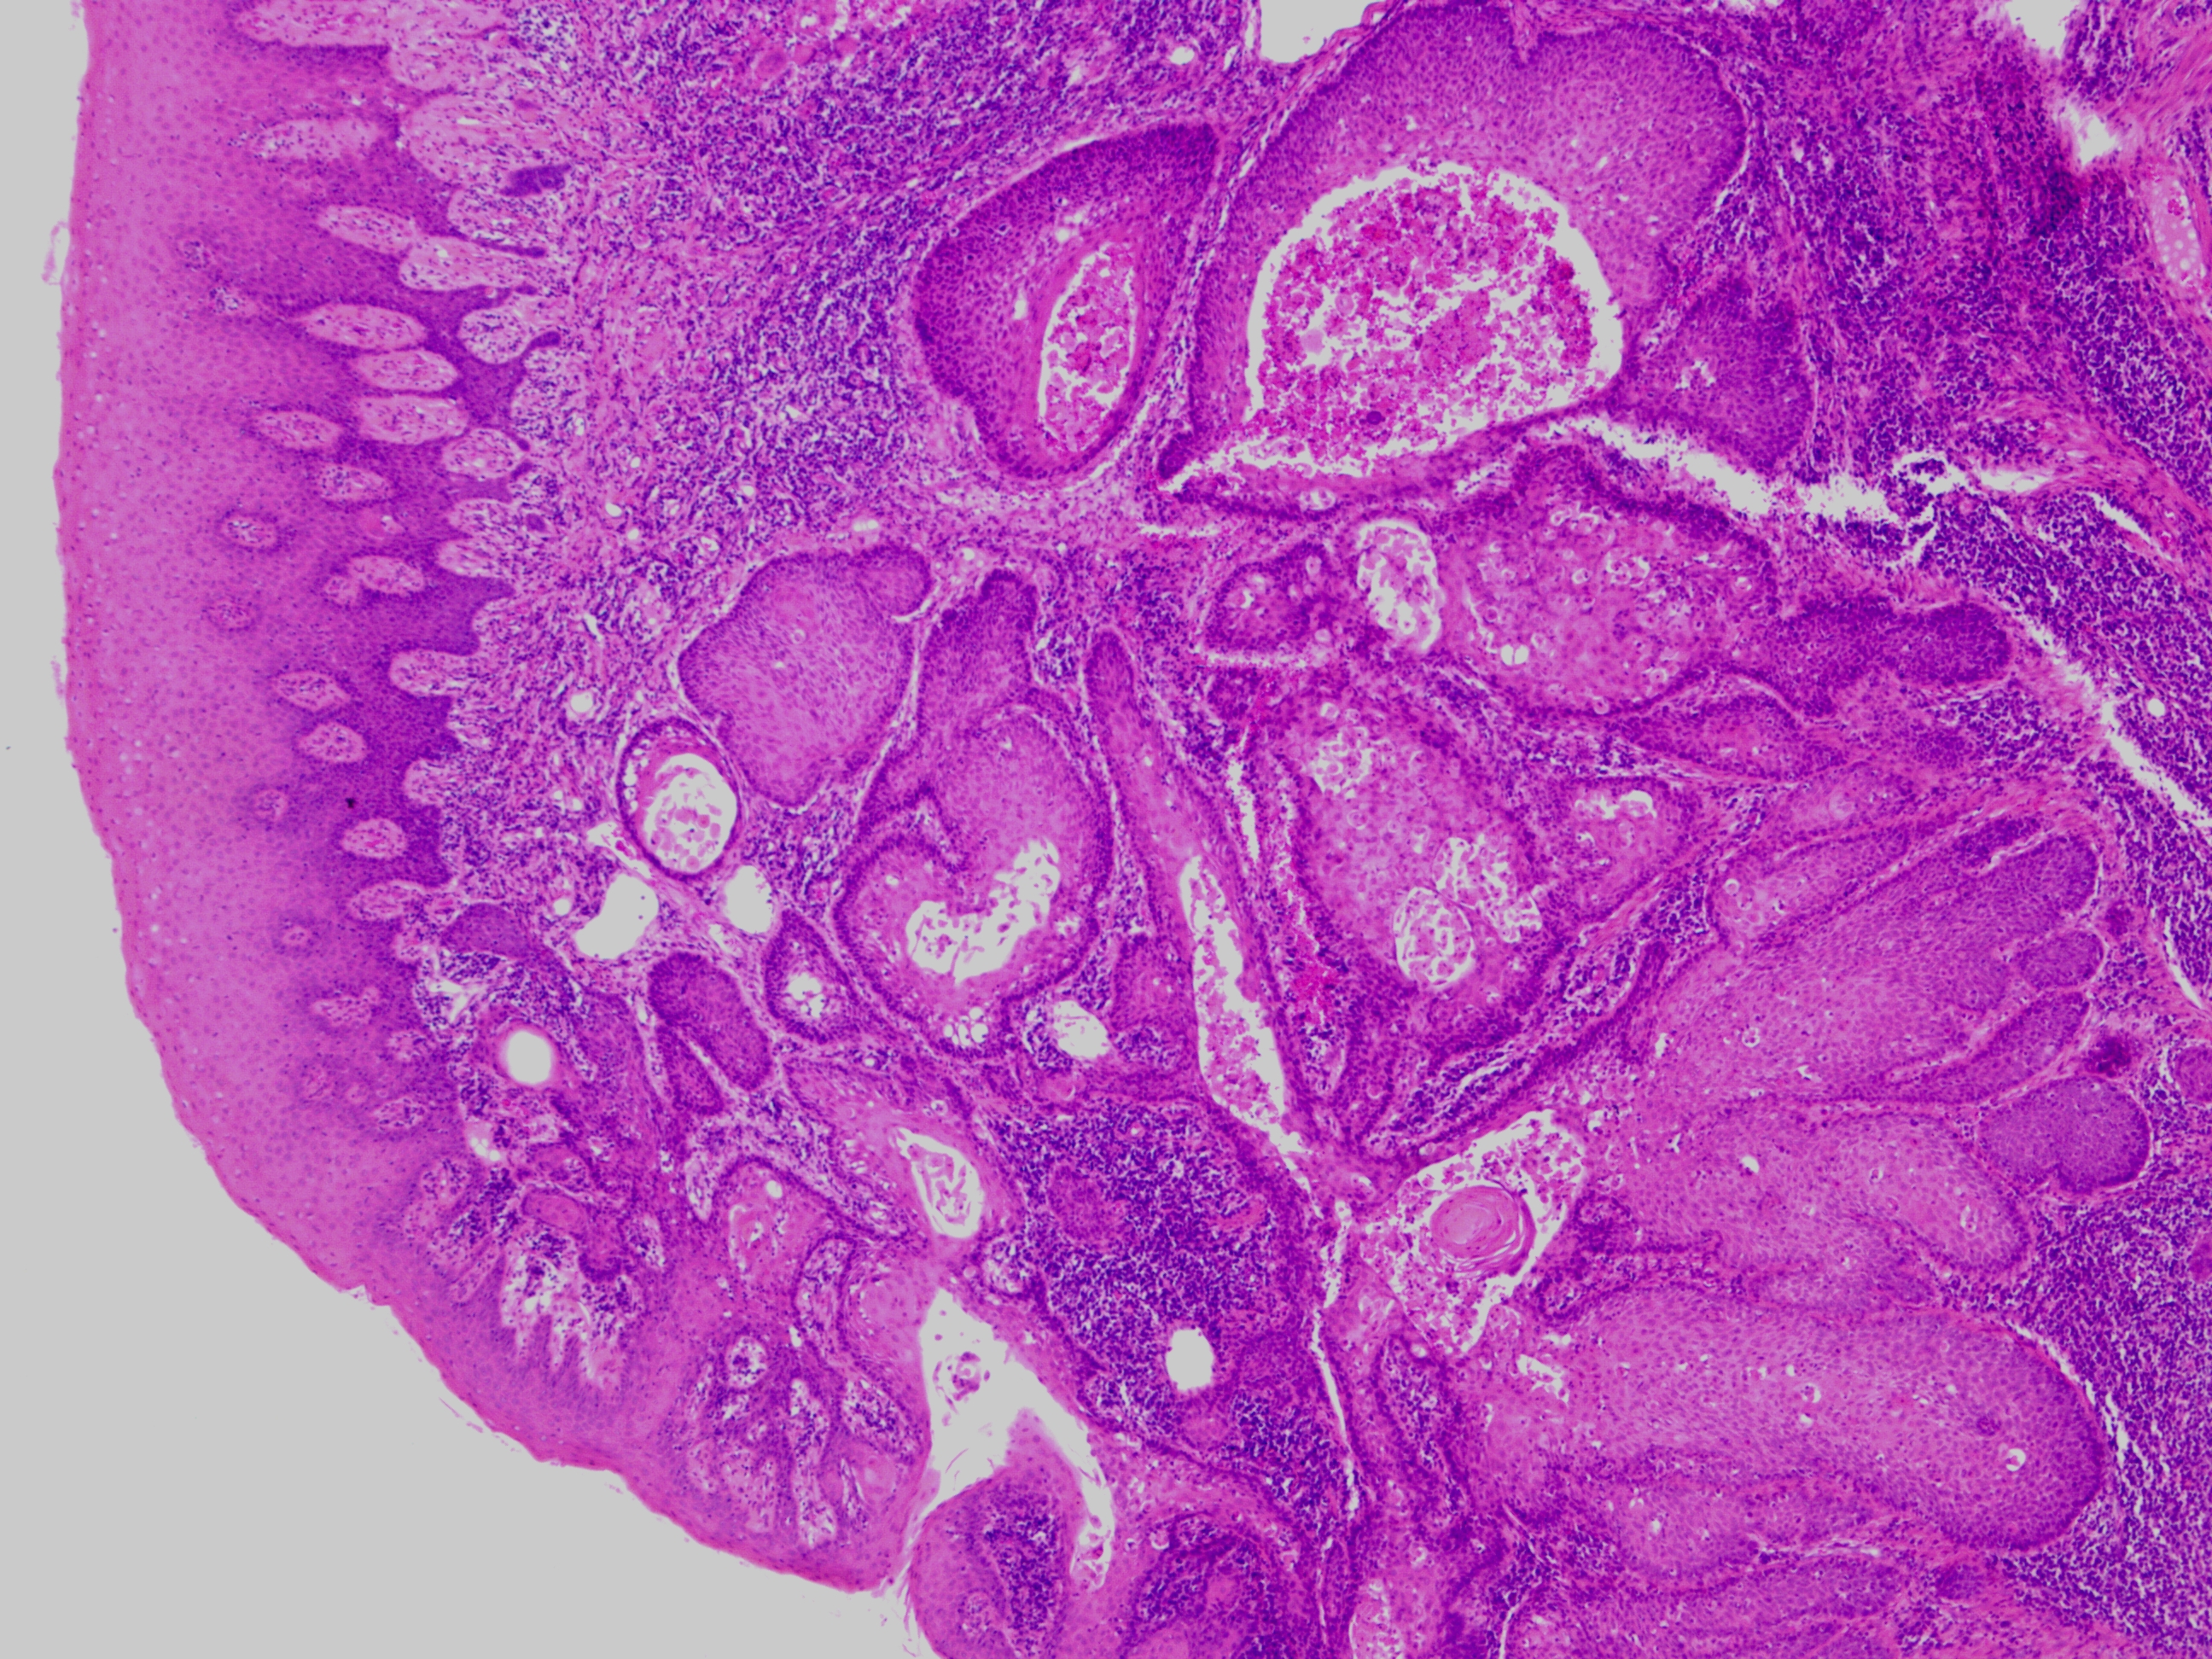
(H&E, original magnification x40)
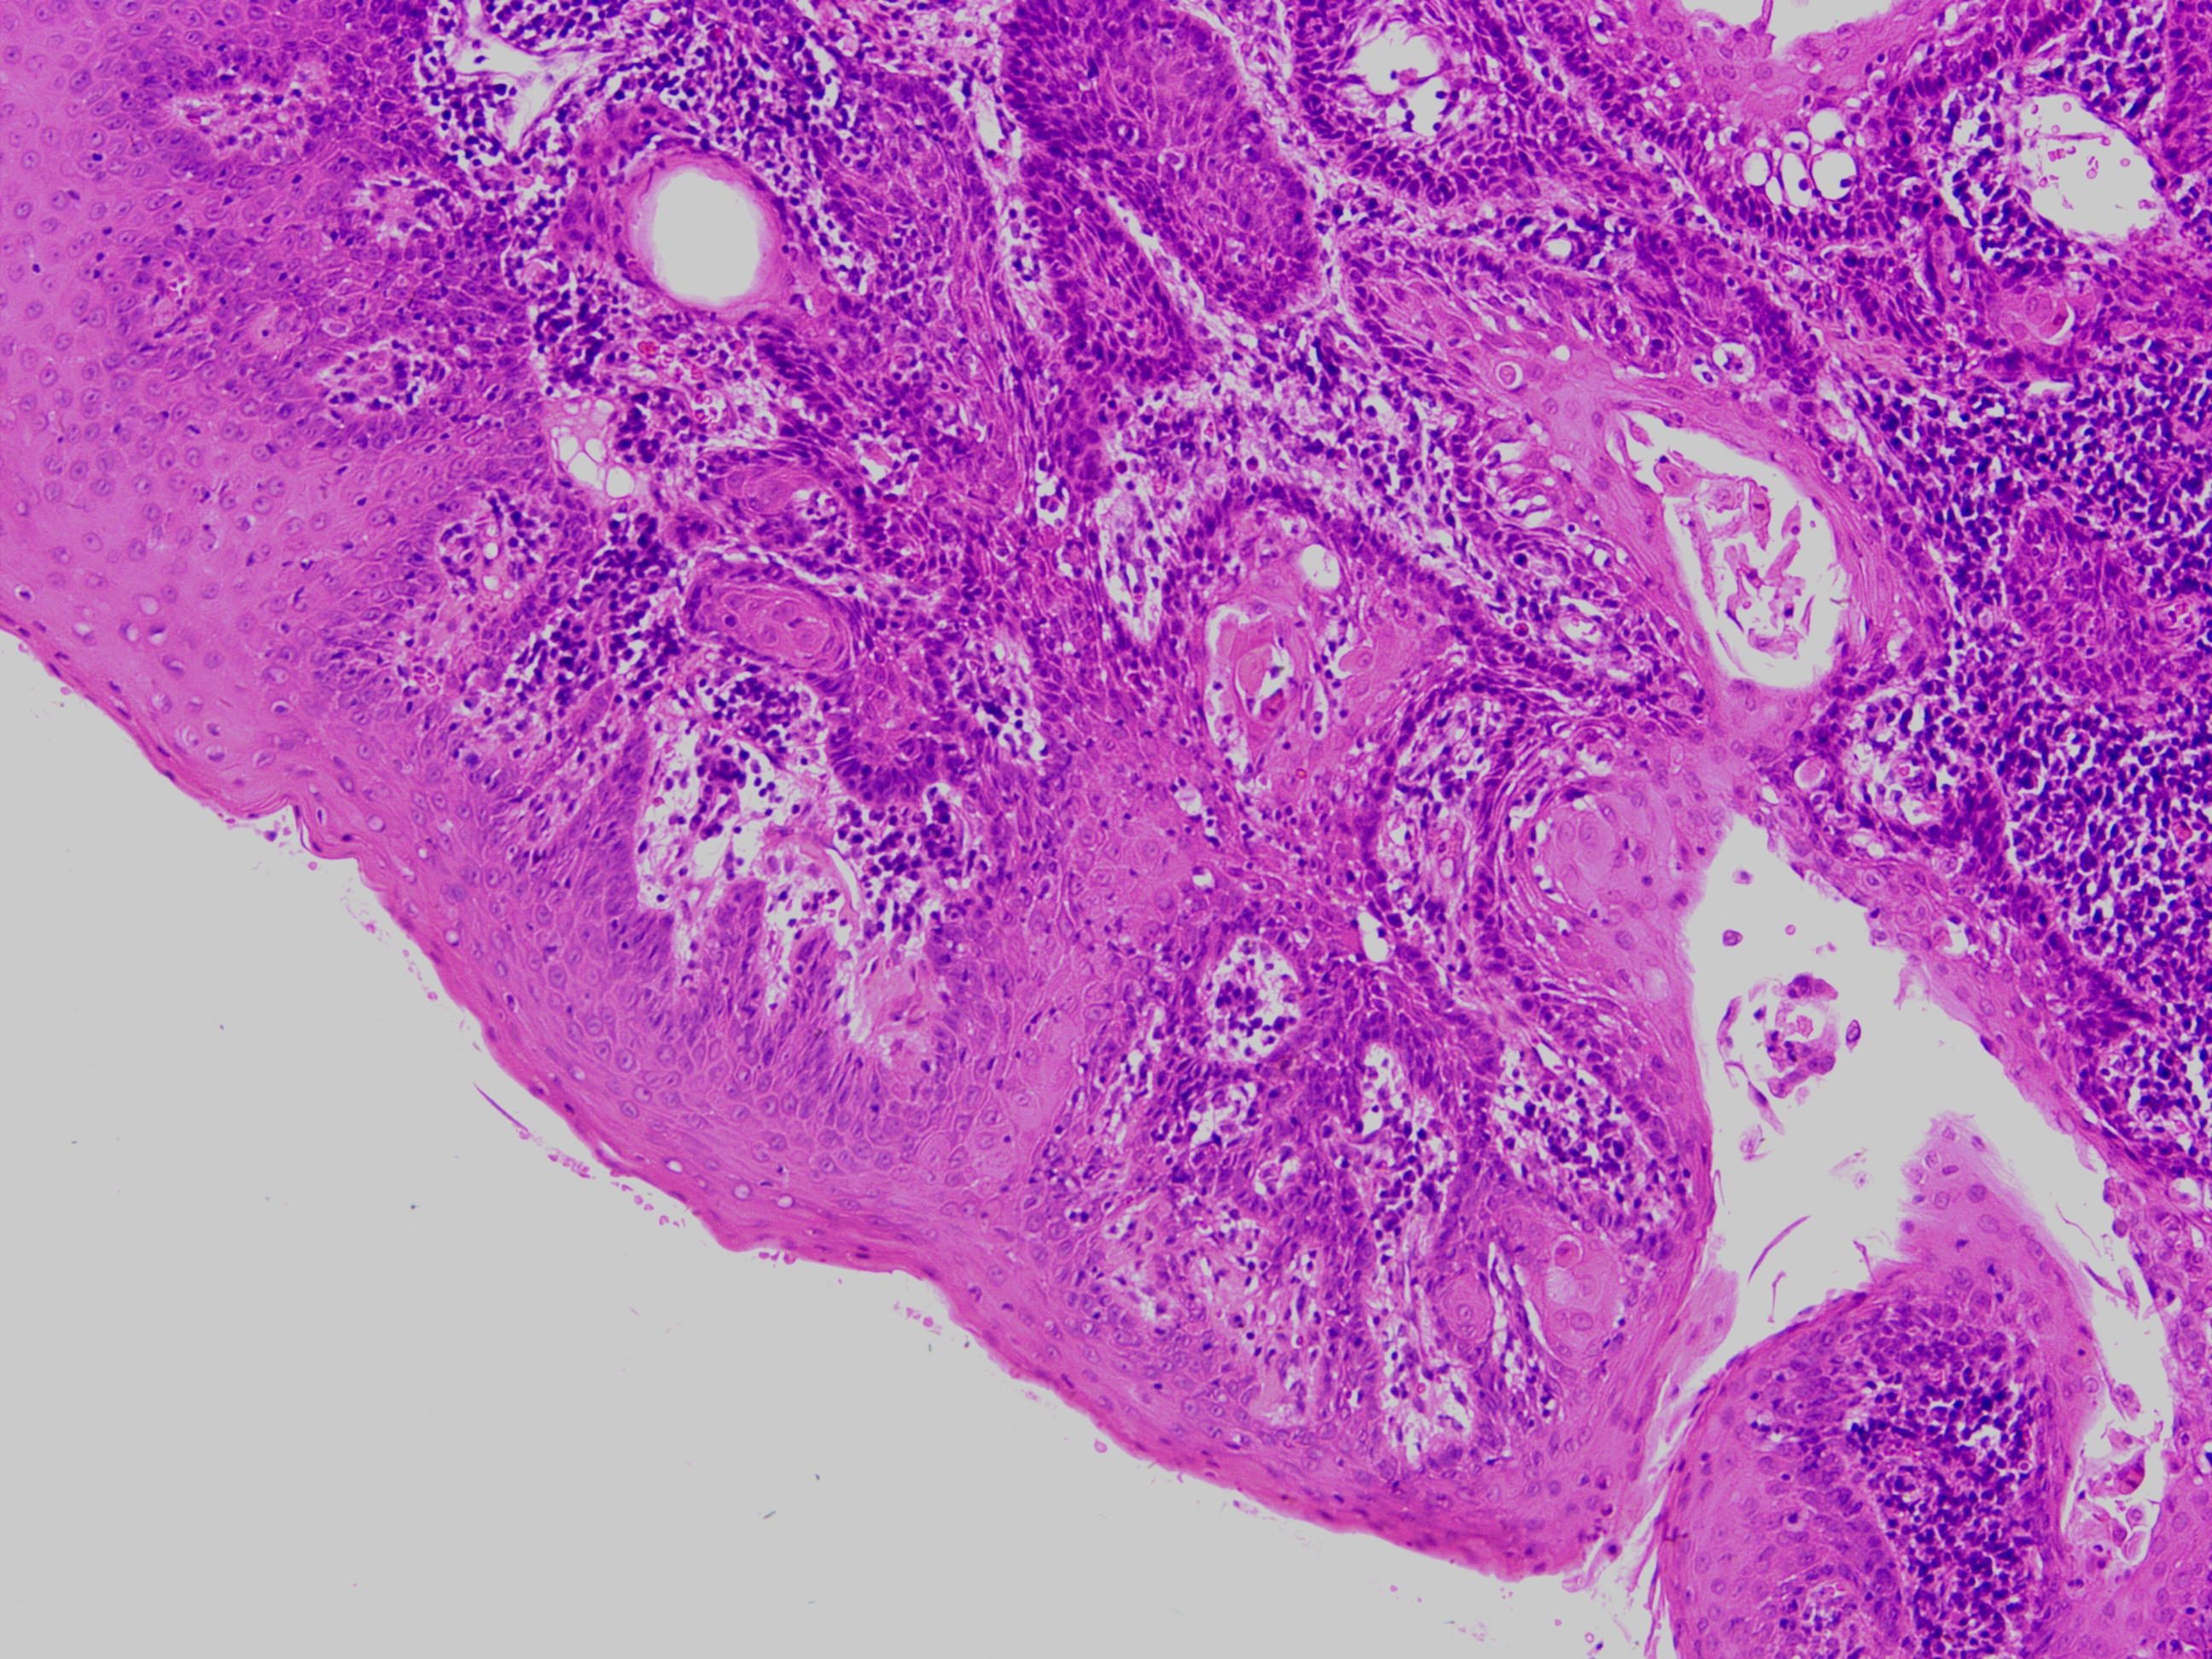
(H&E, original magnification x100)
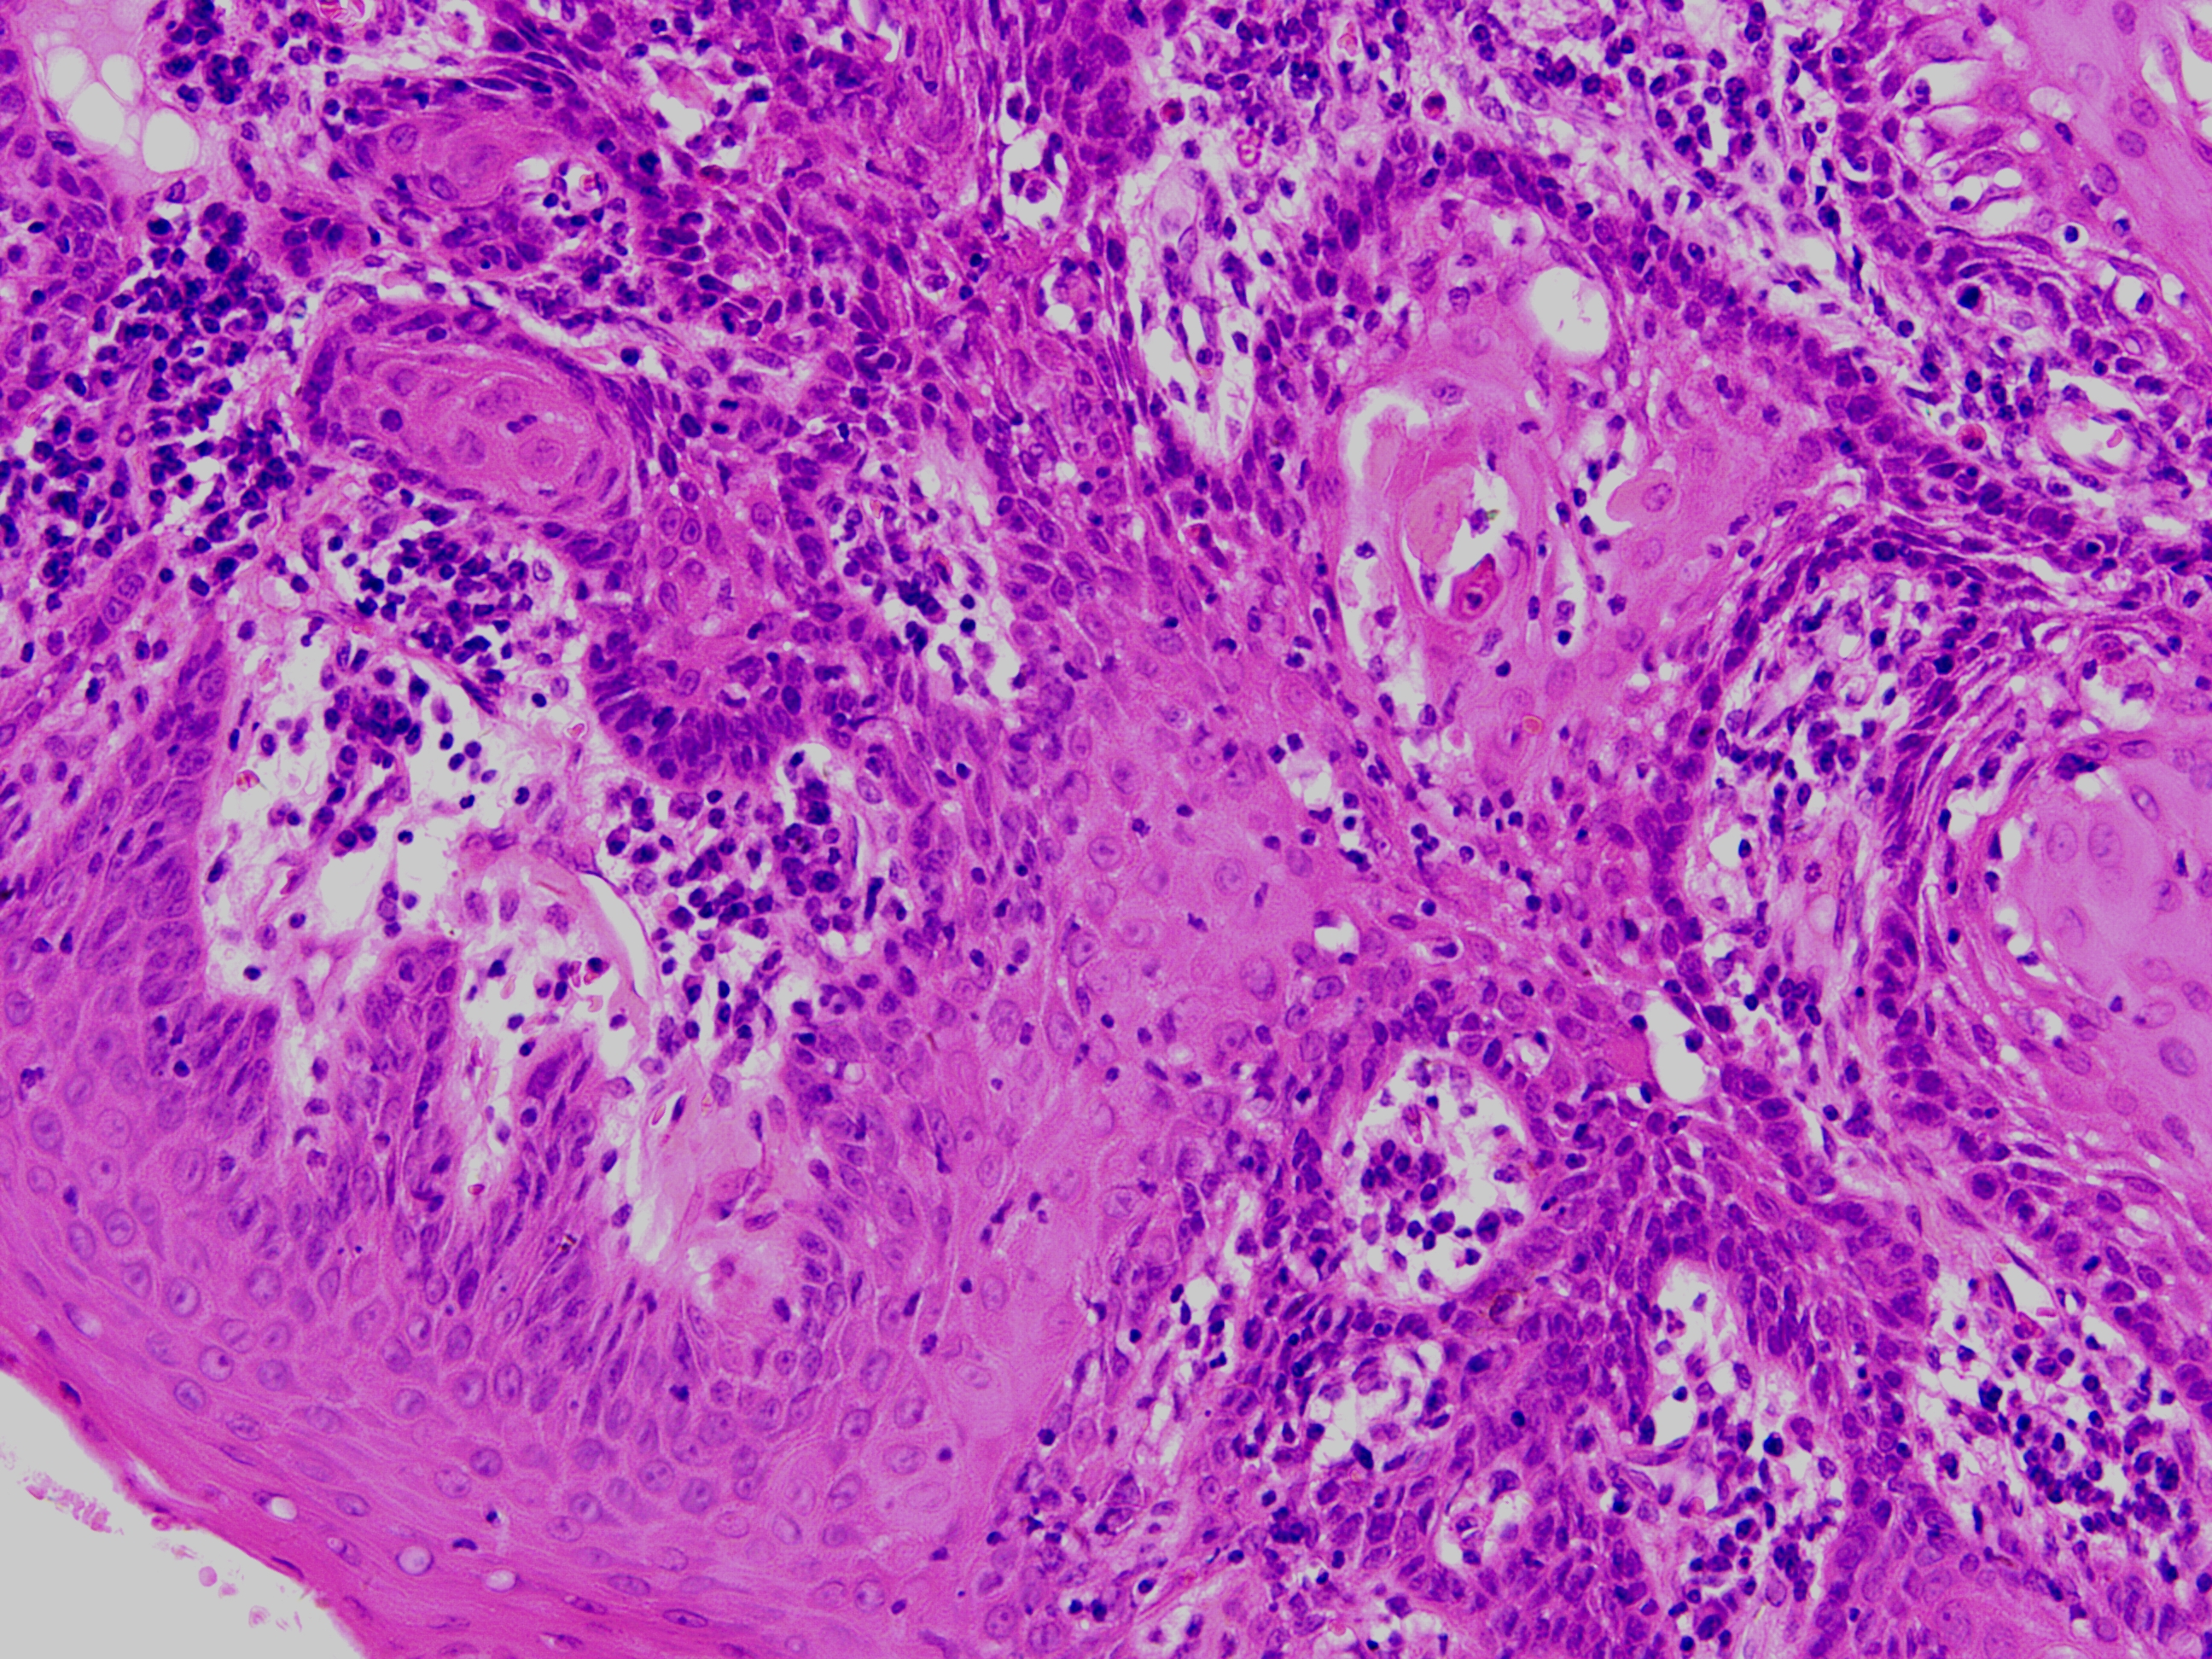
(H&E, original magnification x200)
Paraffin section from the oropharynx or palate, H&E: three microscope photos from the lesion.
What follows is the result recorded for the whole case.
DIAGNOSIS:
Squamous cell carcinoma, moderately differentiated.